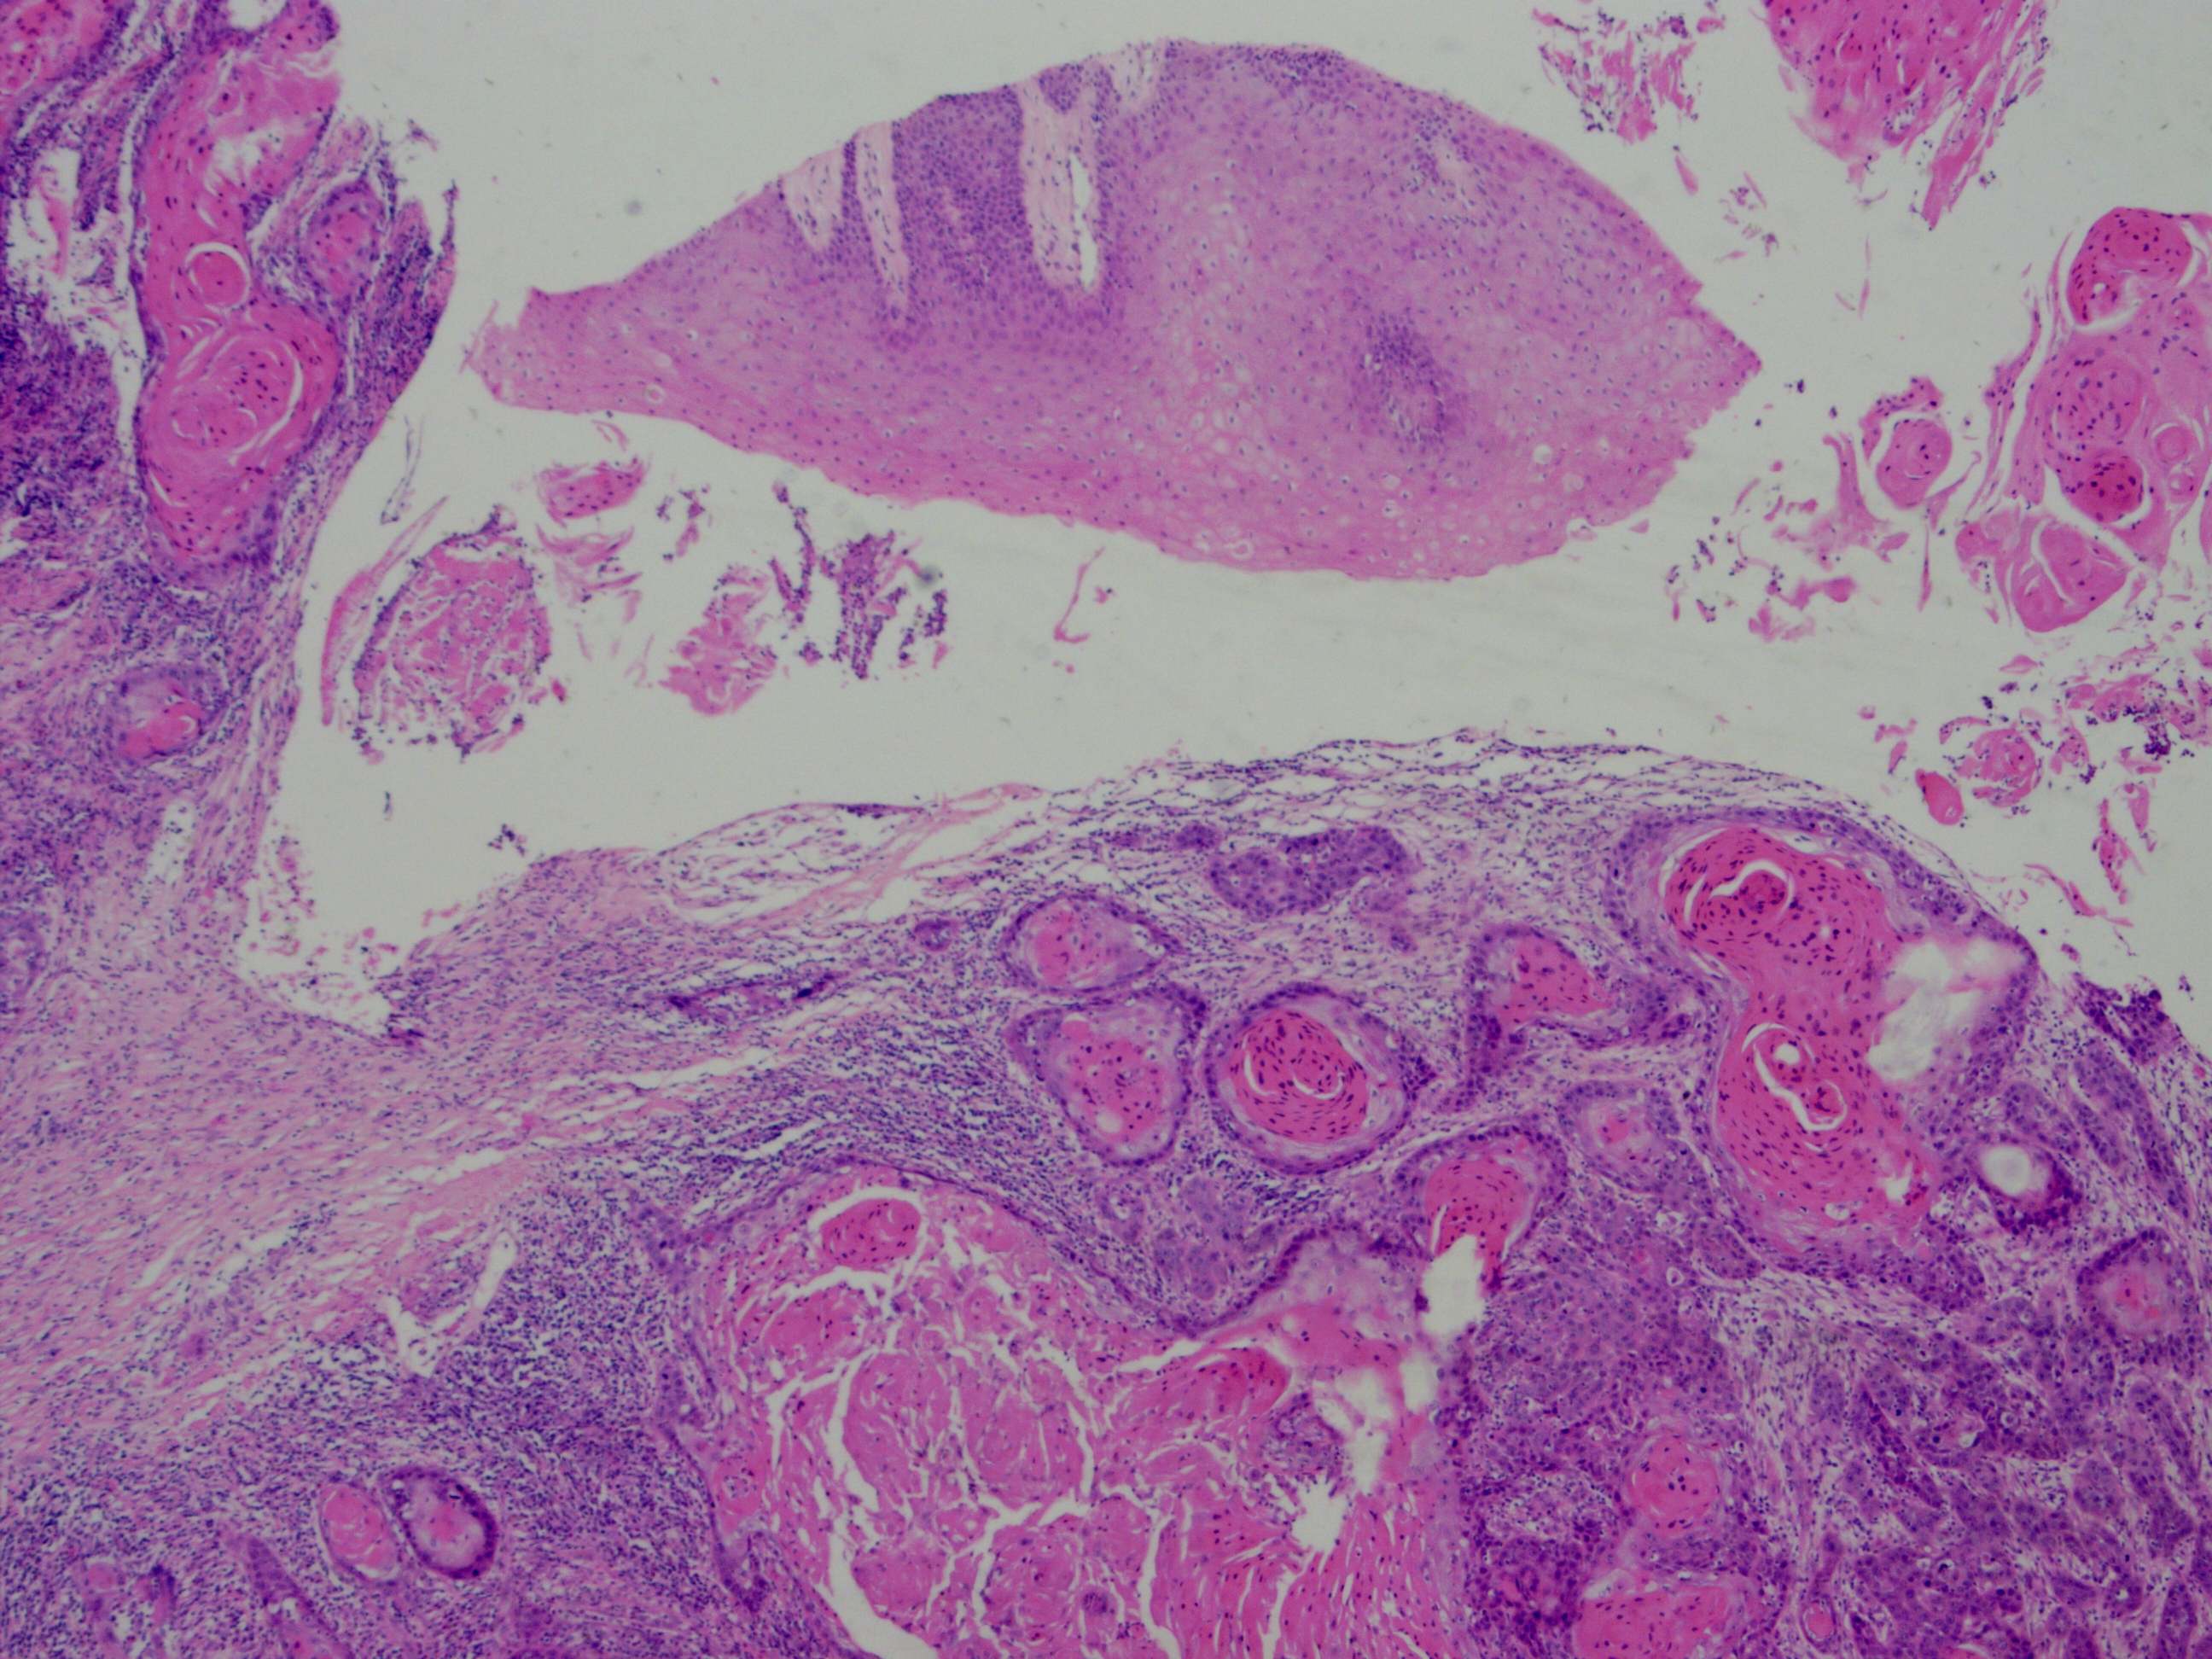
View 1: original magnification x40.
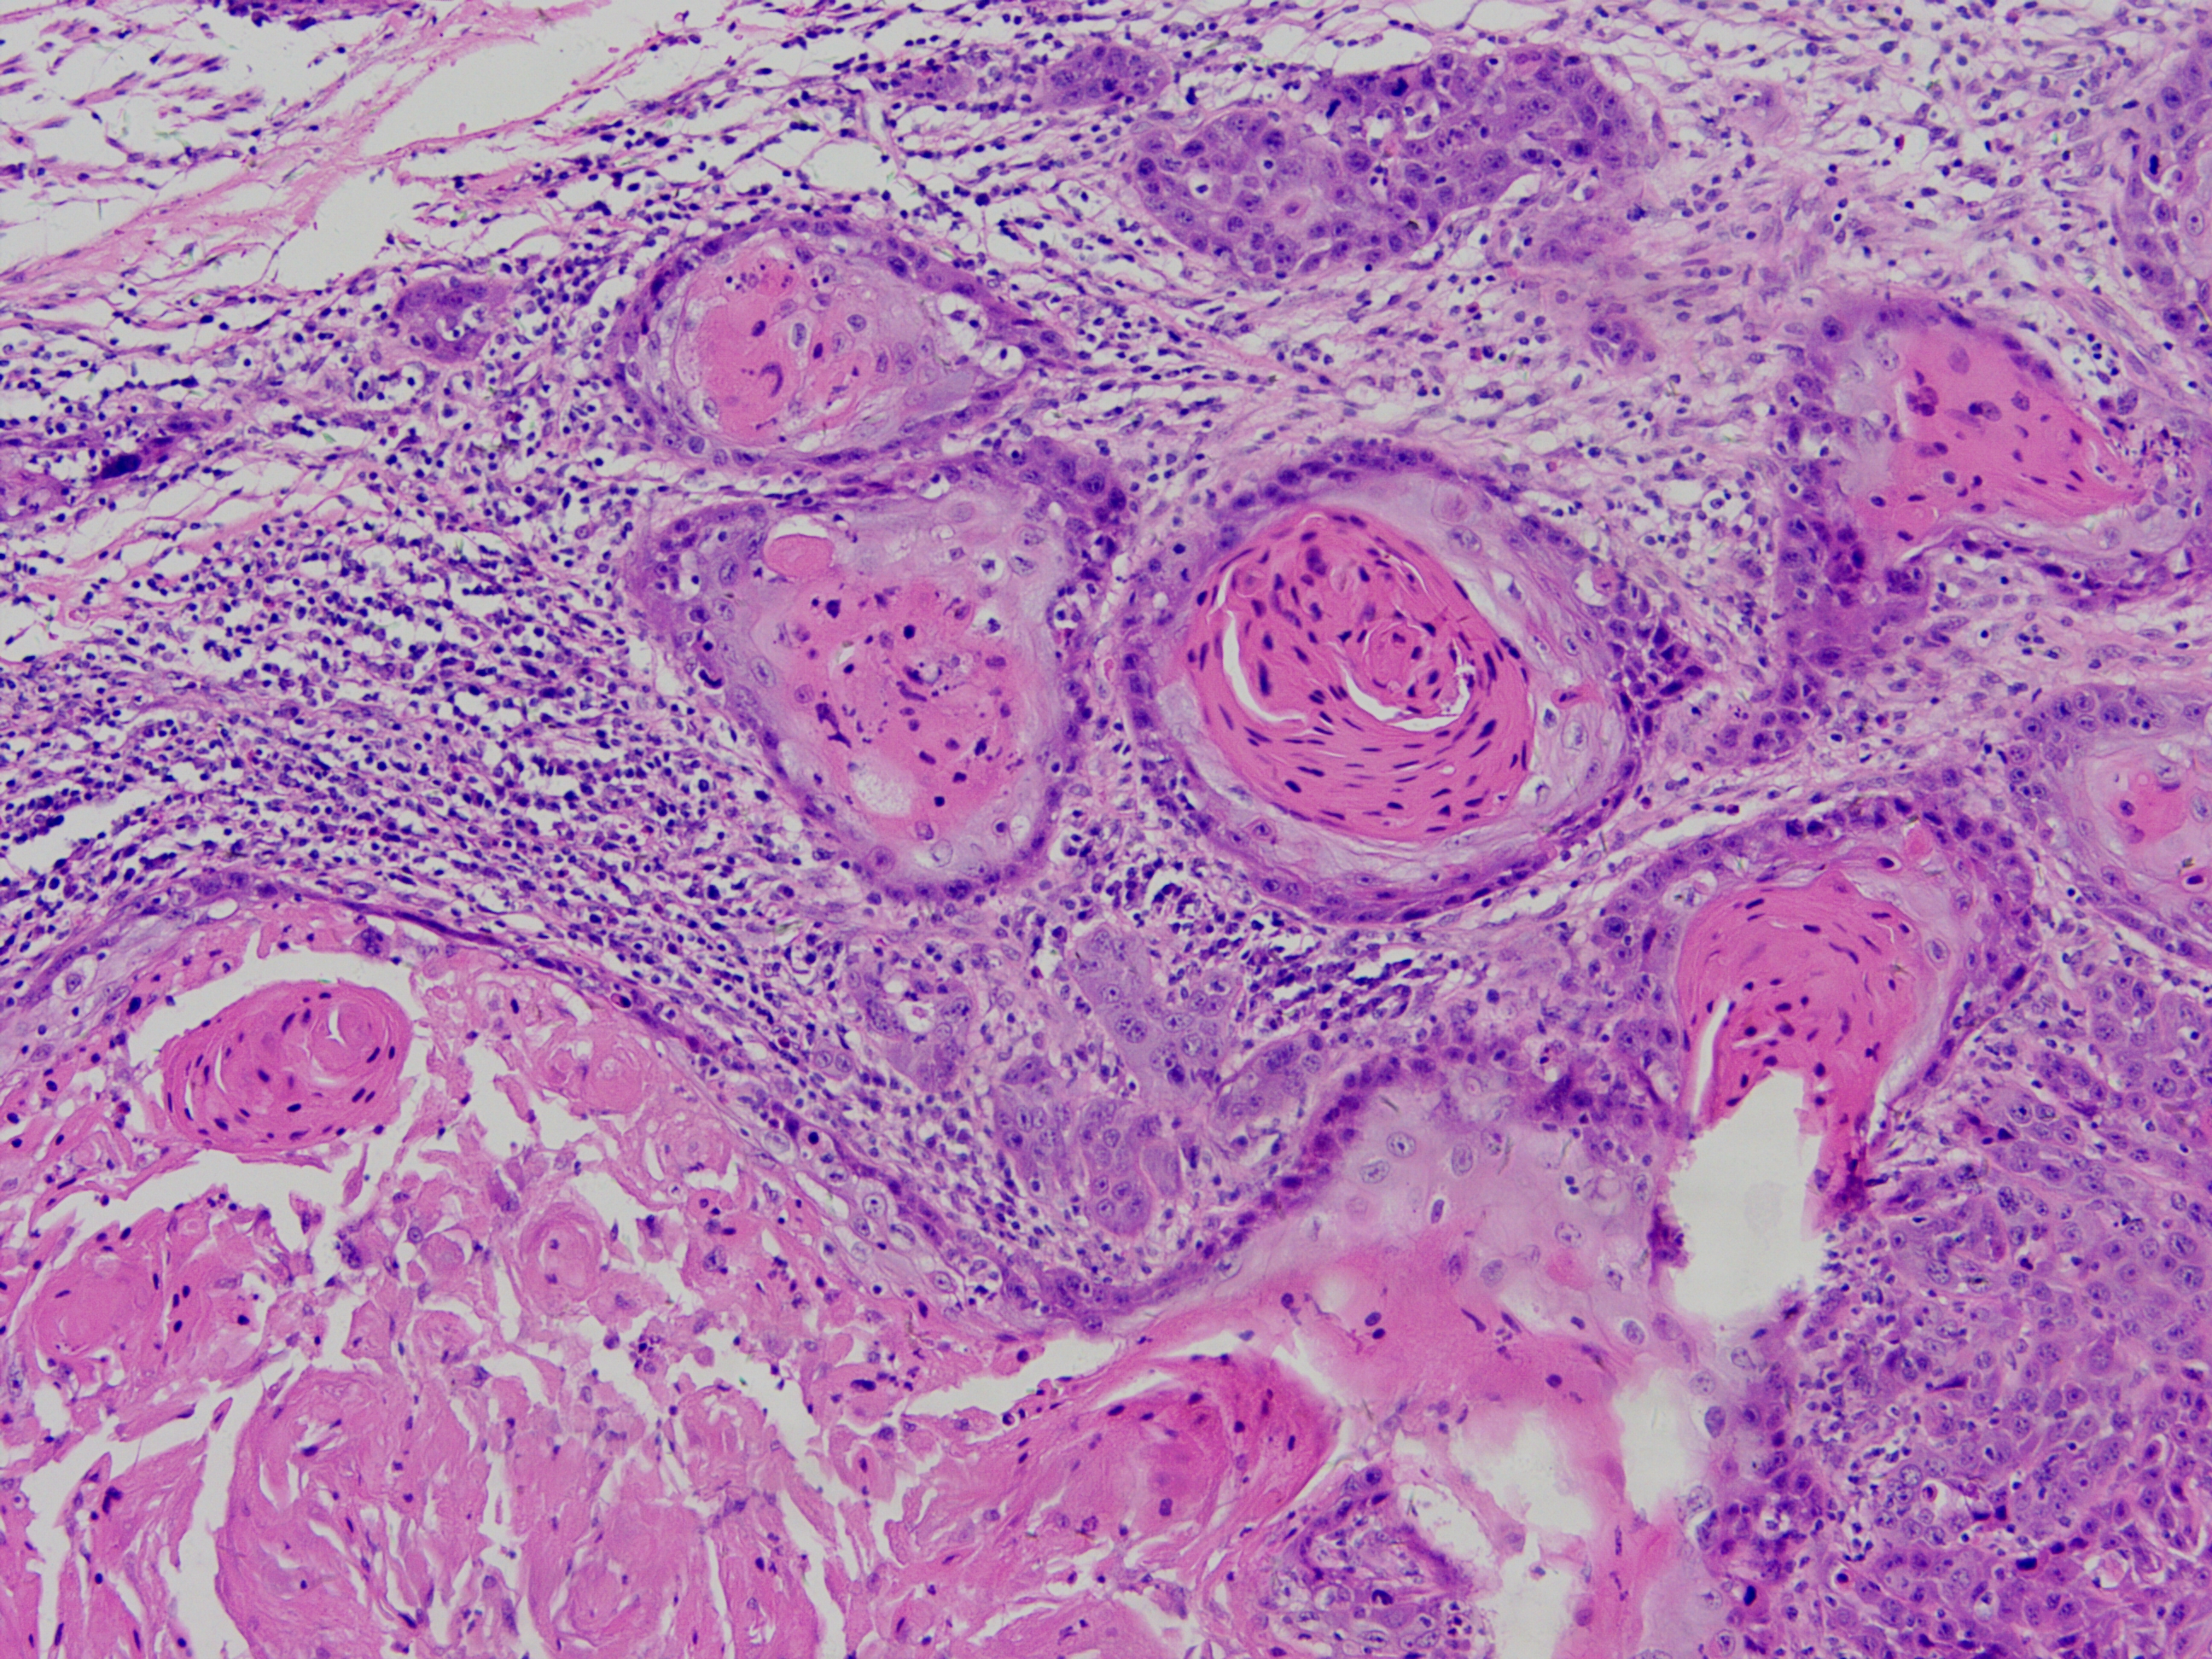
View 2: original magnification x100.
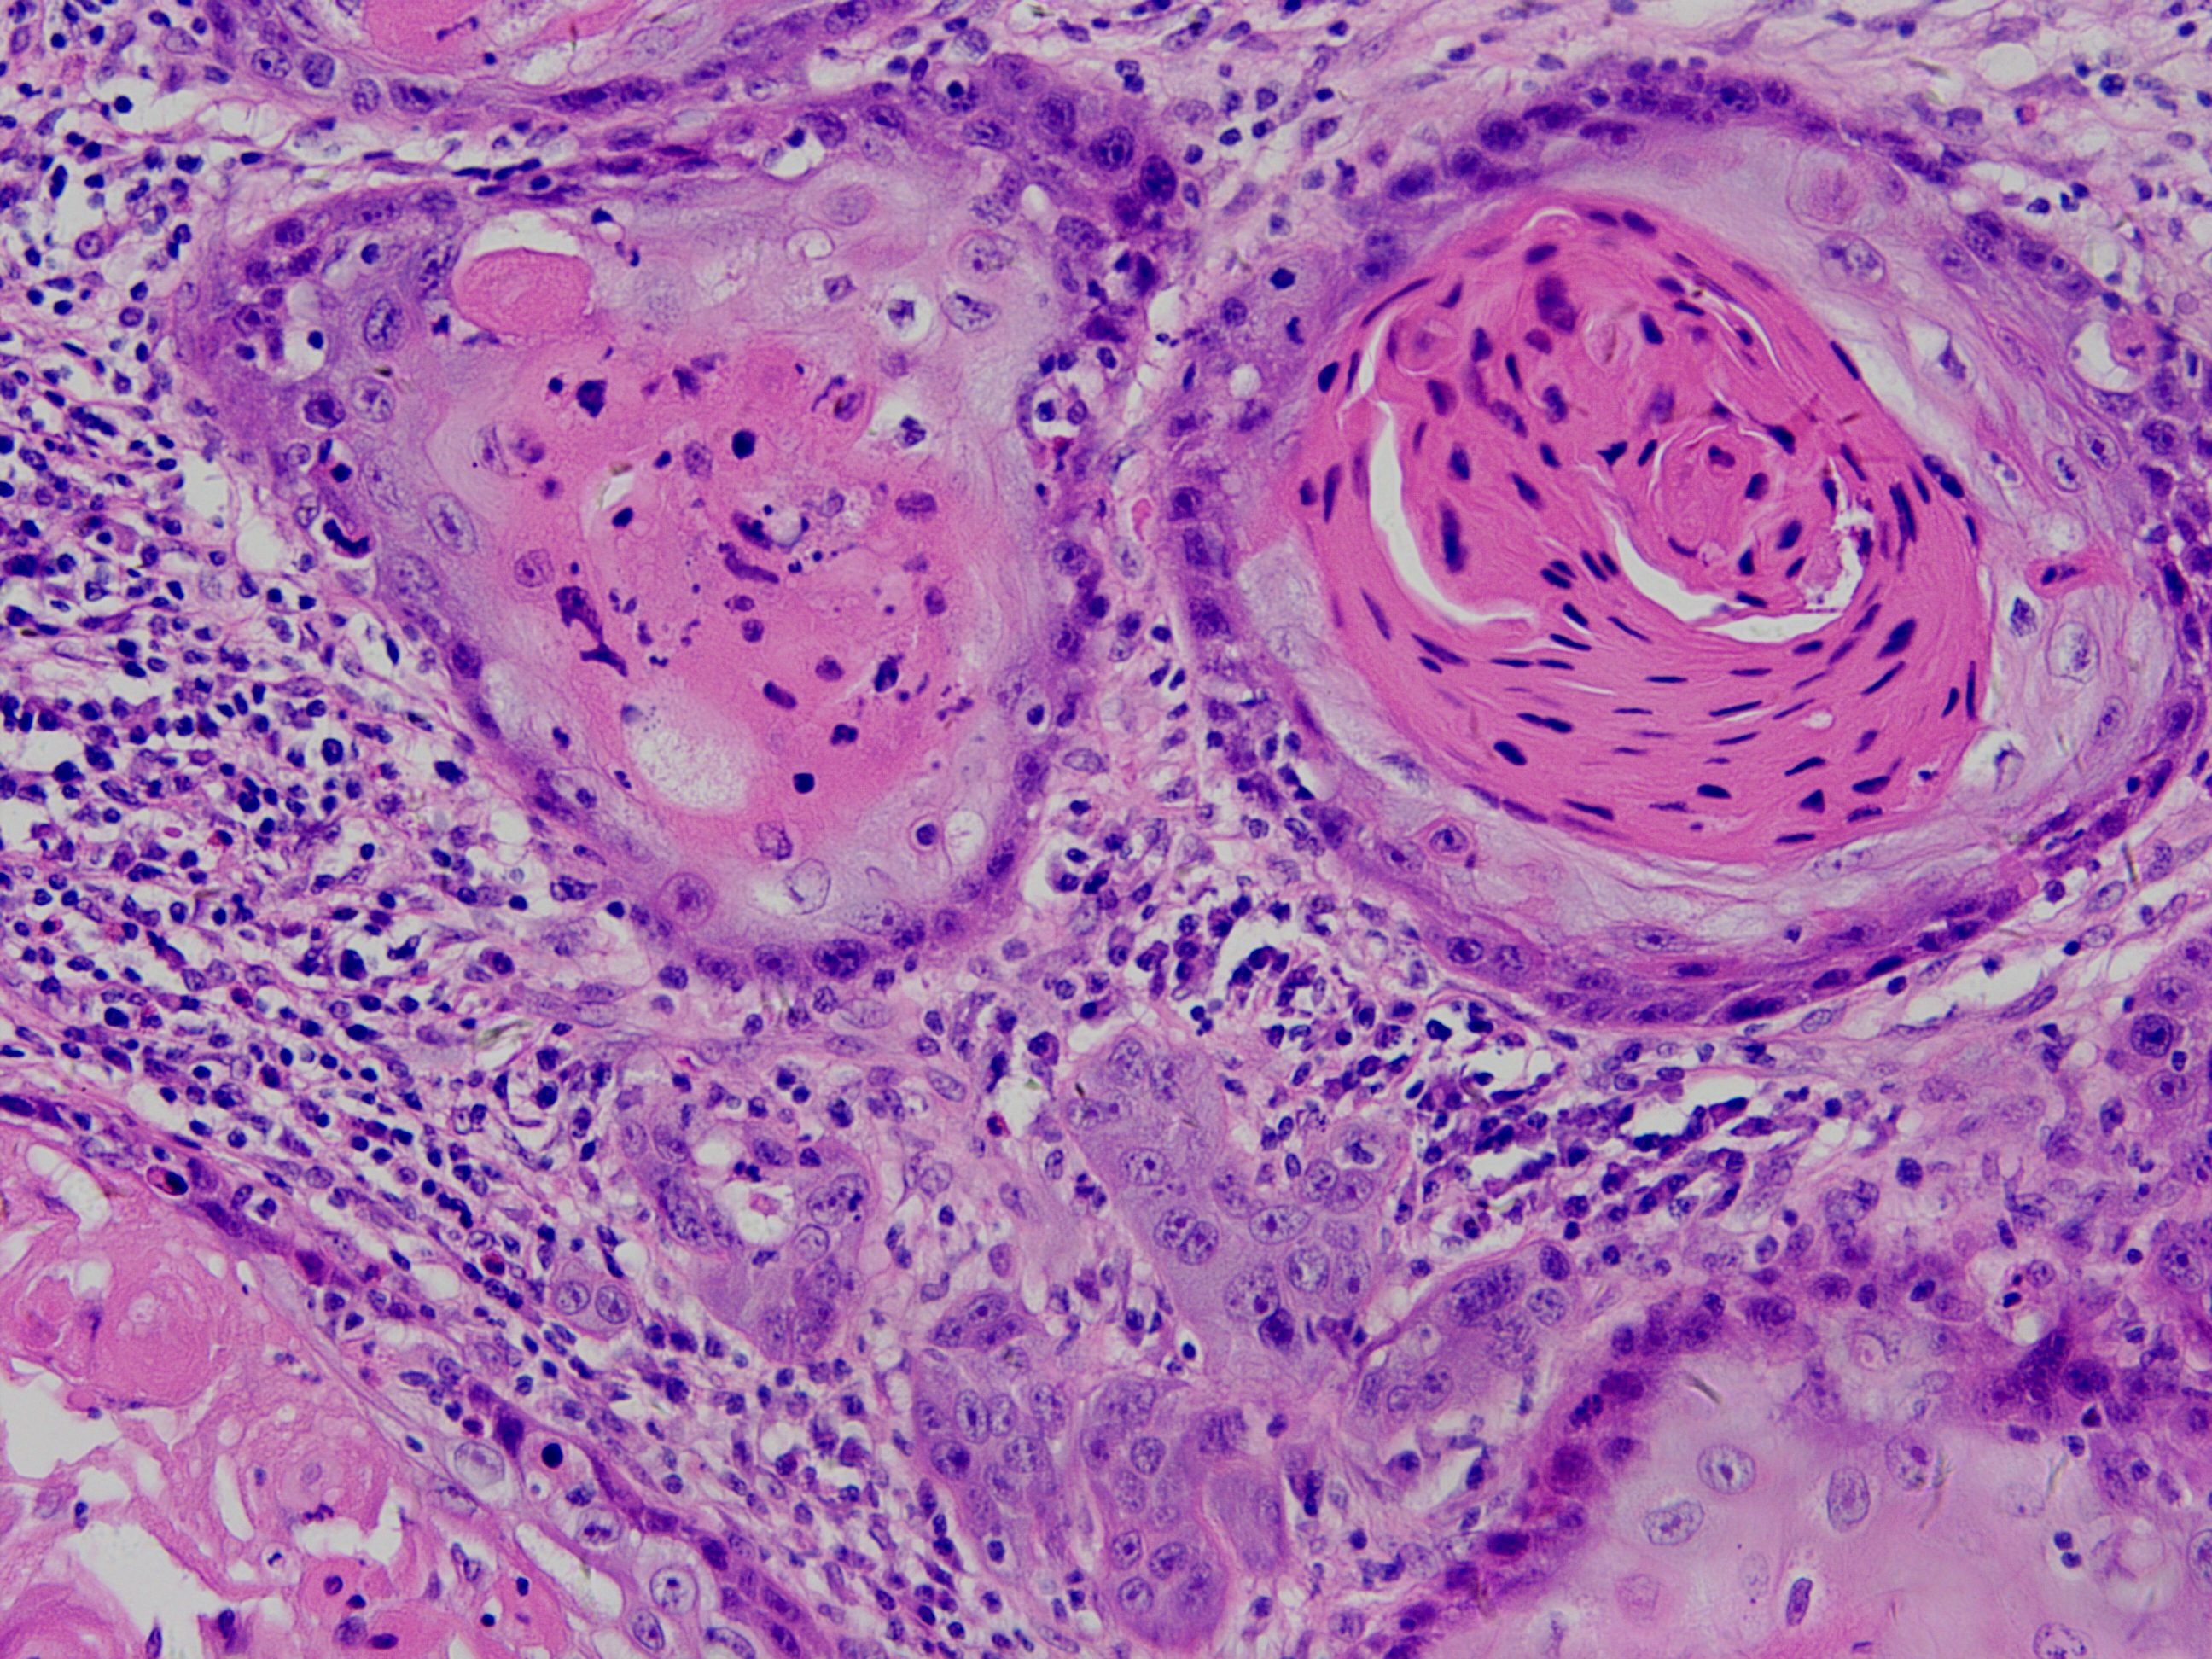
View 3: original magnification x200.
Formalin-fixed, paraffin-embedded tissue from the gingiva or jaw, stained with H&E; three microscope photos from the lesion.
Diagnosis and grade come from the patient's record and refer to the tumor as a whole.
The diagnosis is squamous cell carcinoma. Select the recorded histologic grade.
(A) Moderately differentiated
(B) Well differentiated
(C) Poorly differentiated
Answer: (A) Moderately differentiated.